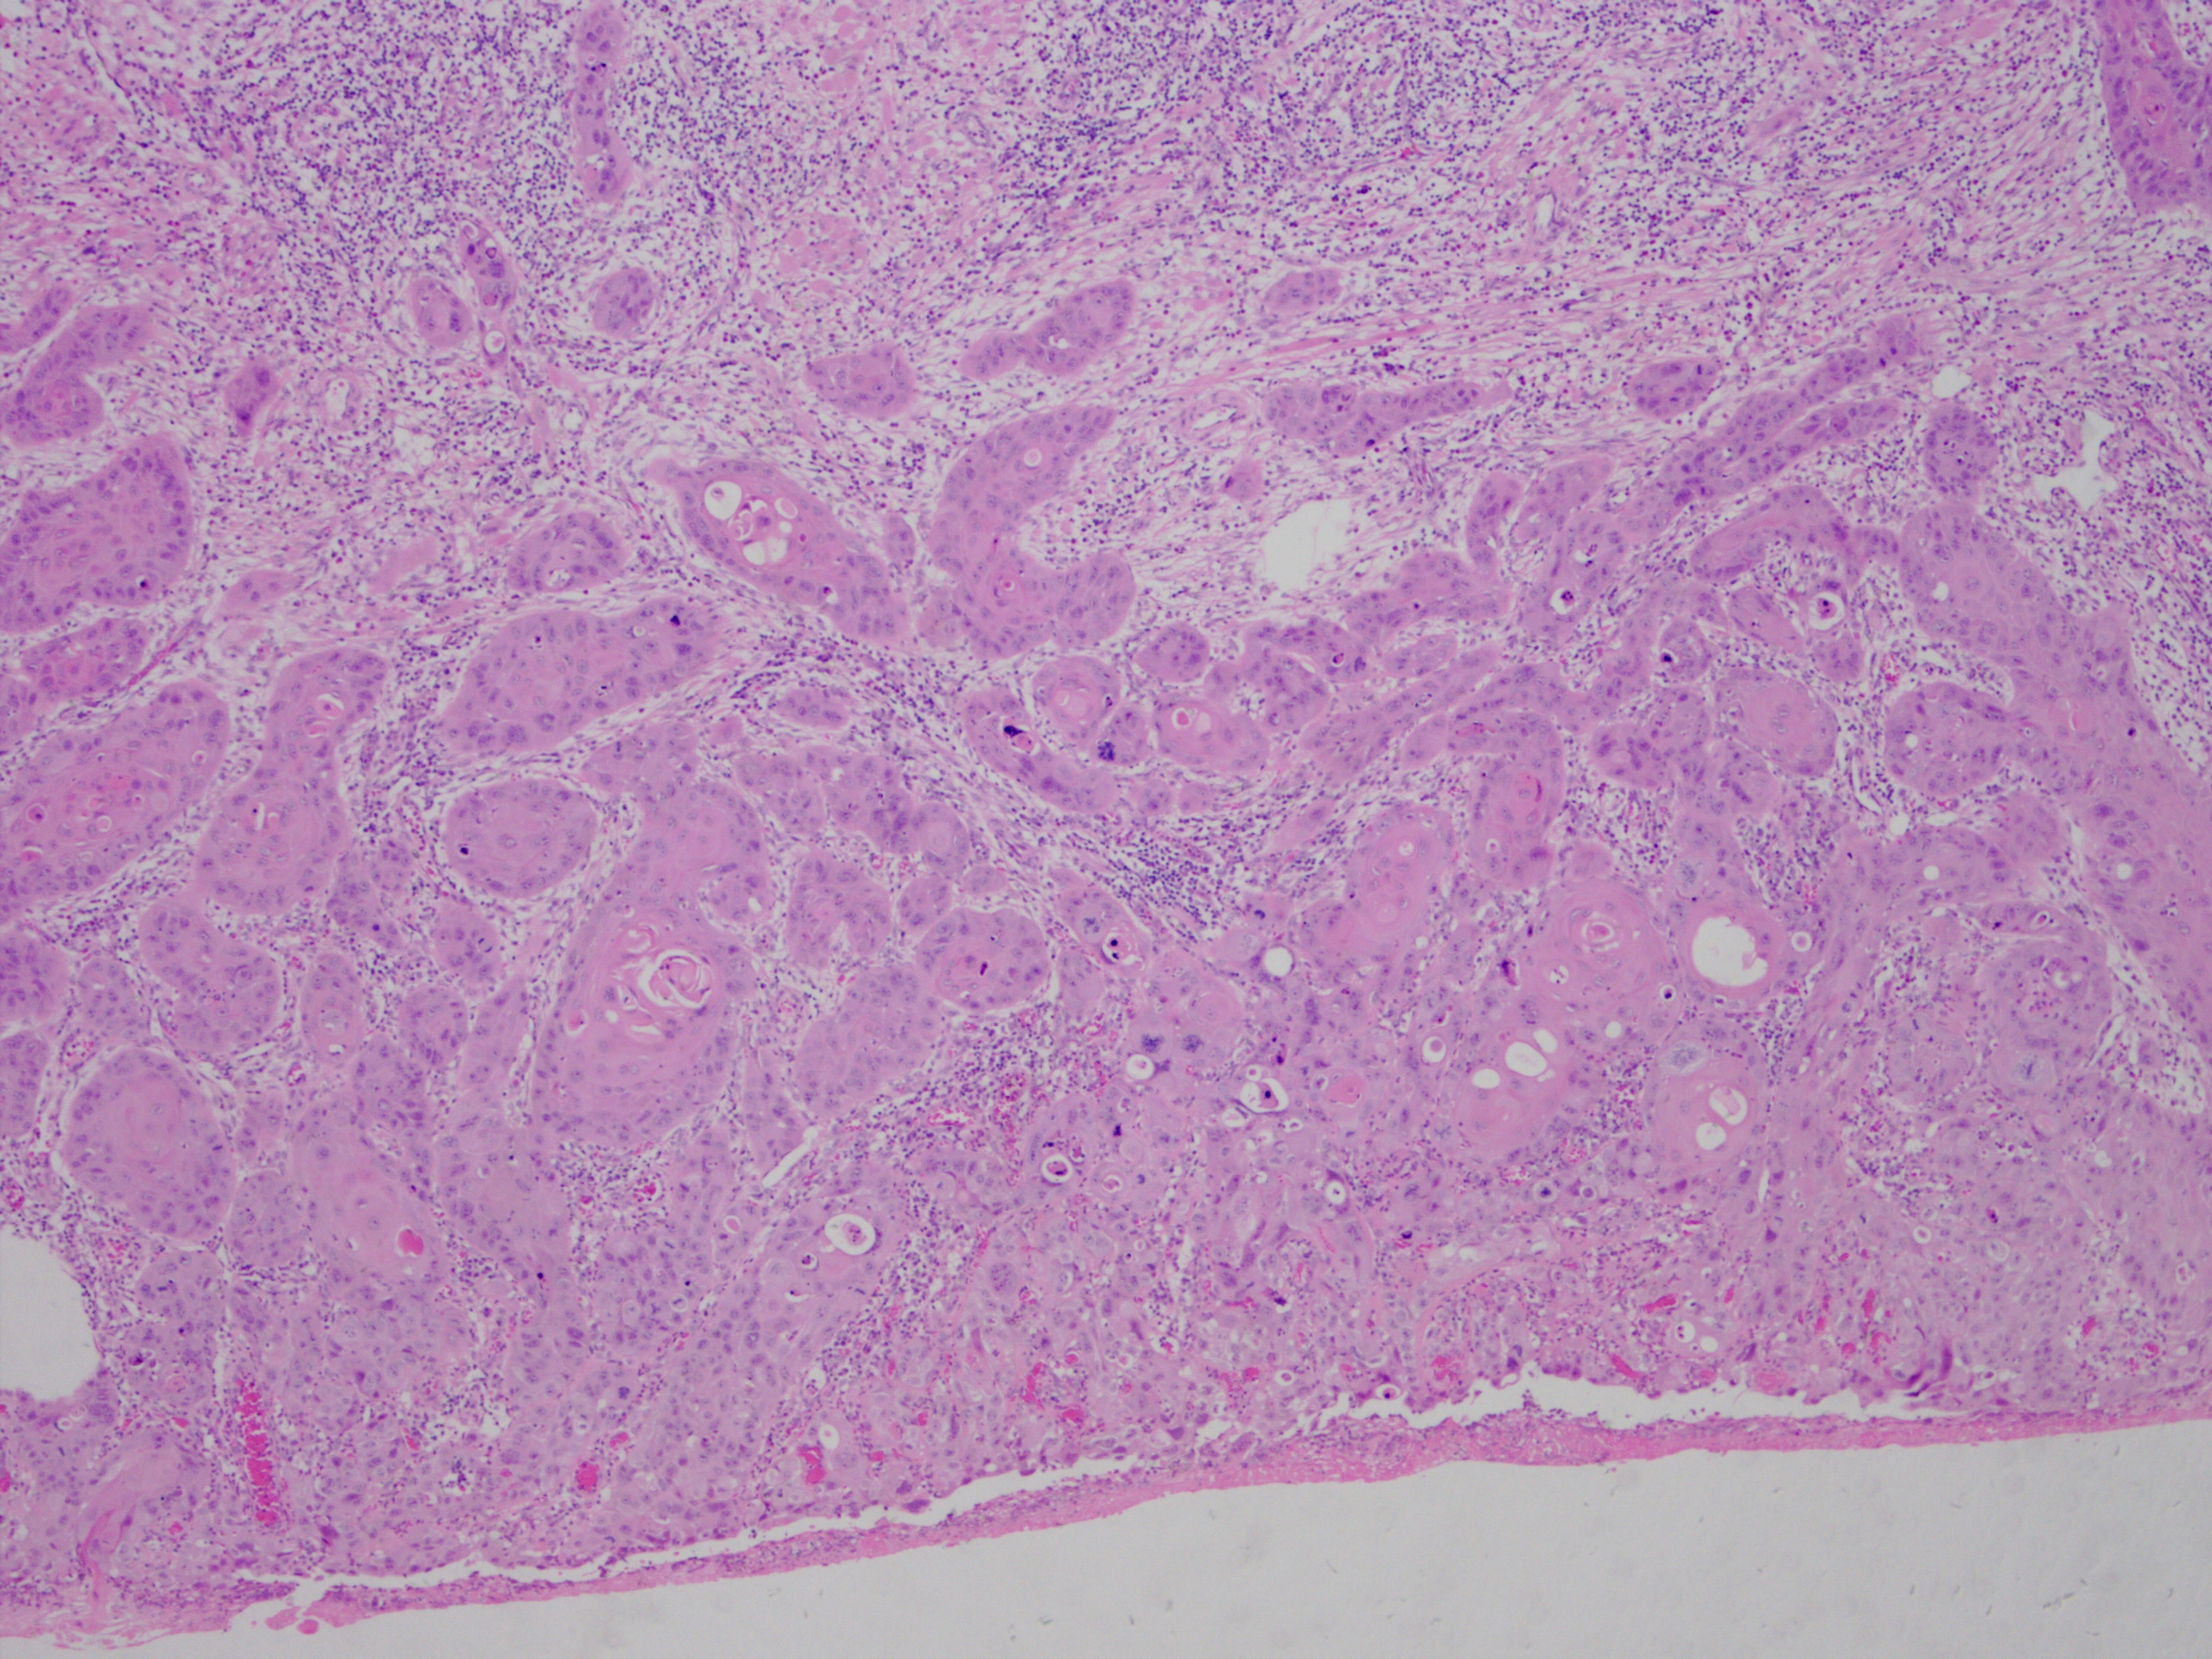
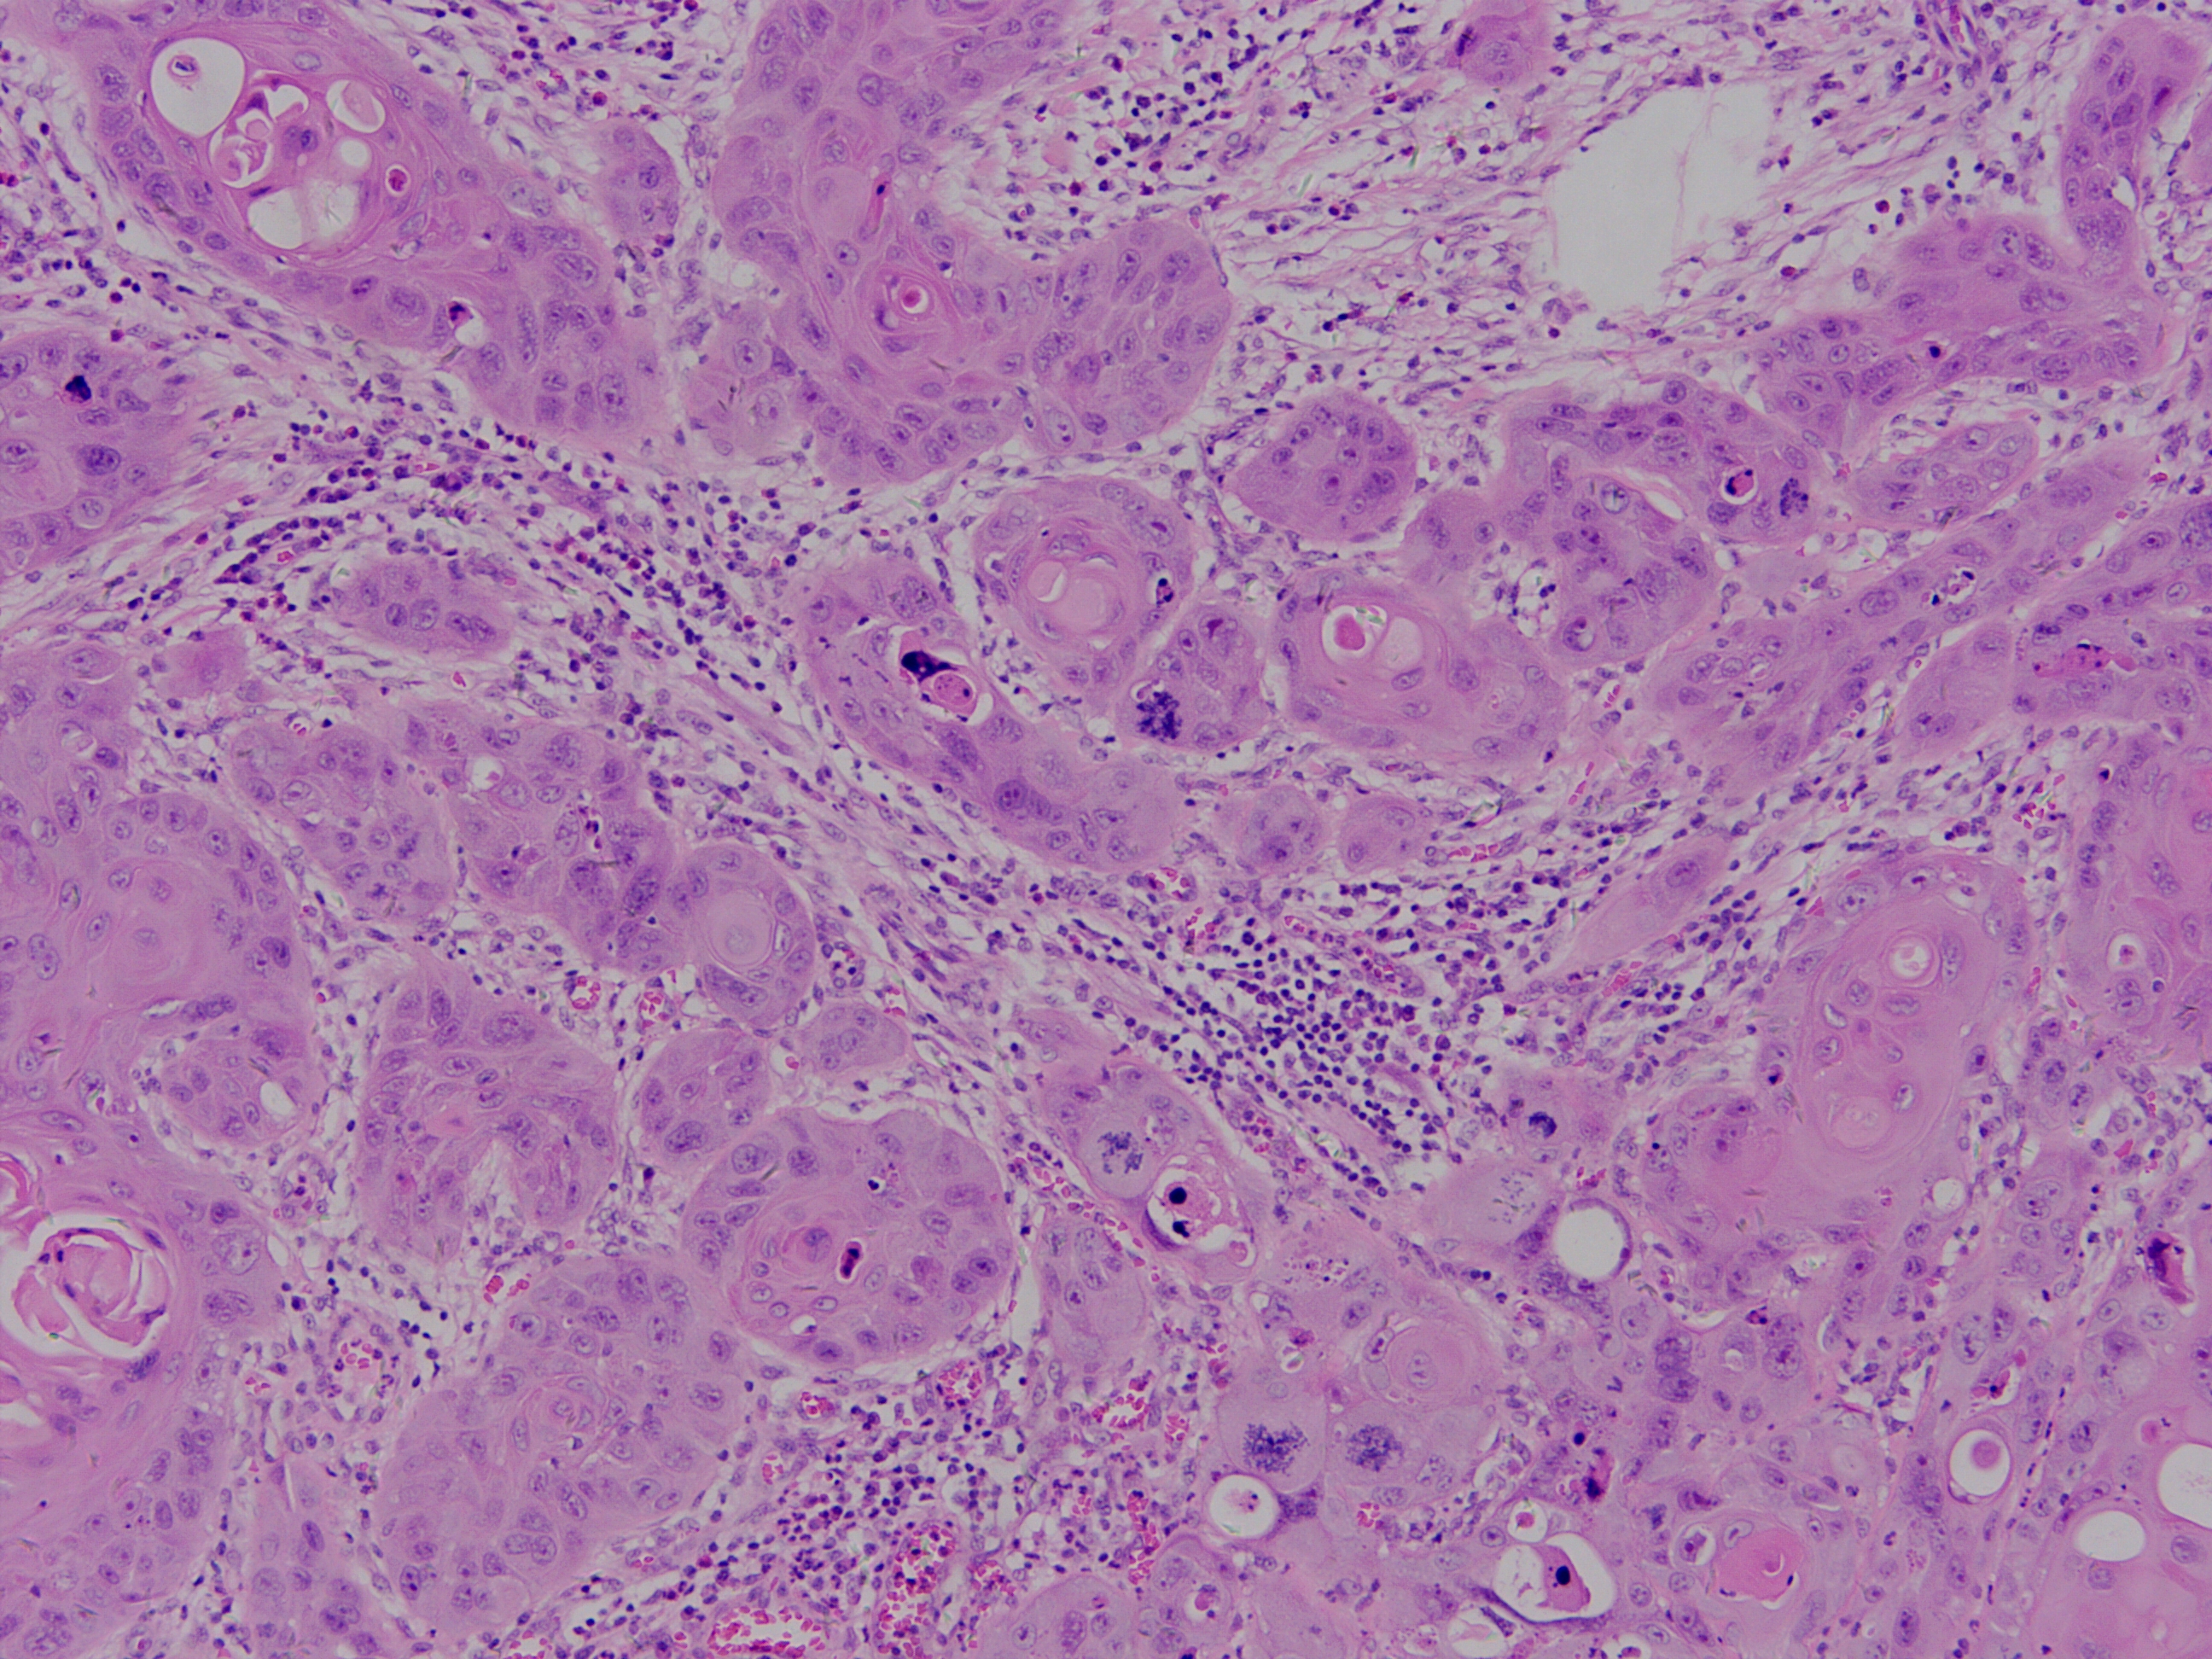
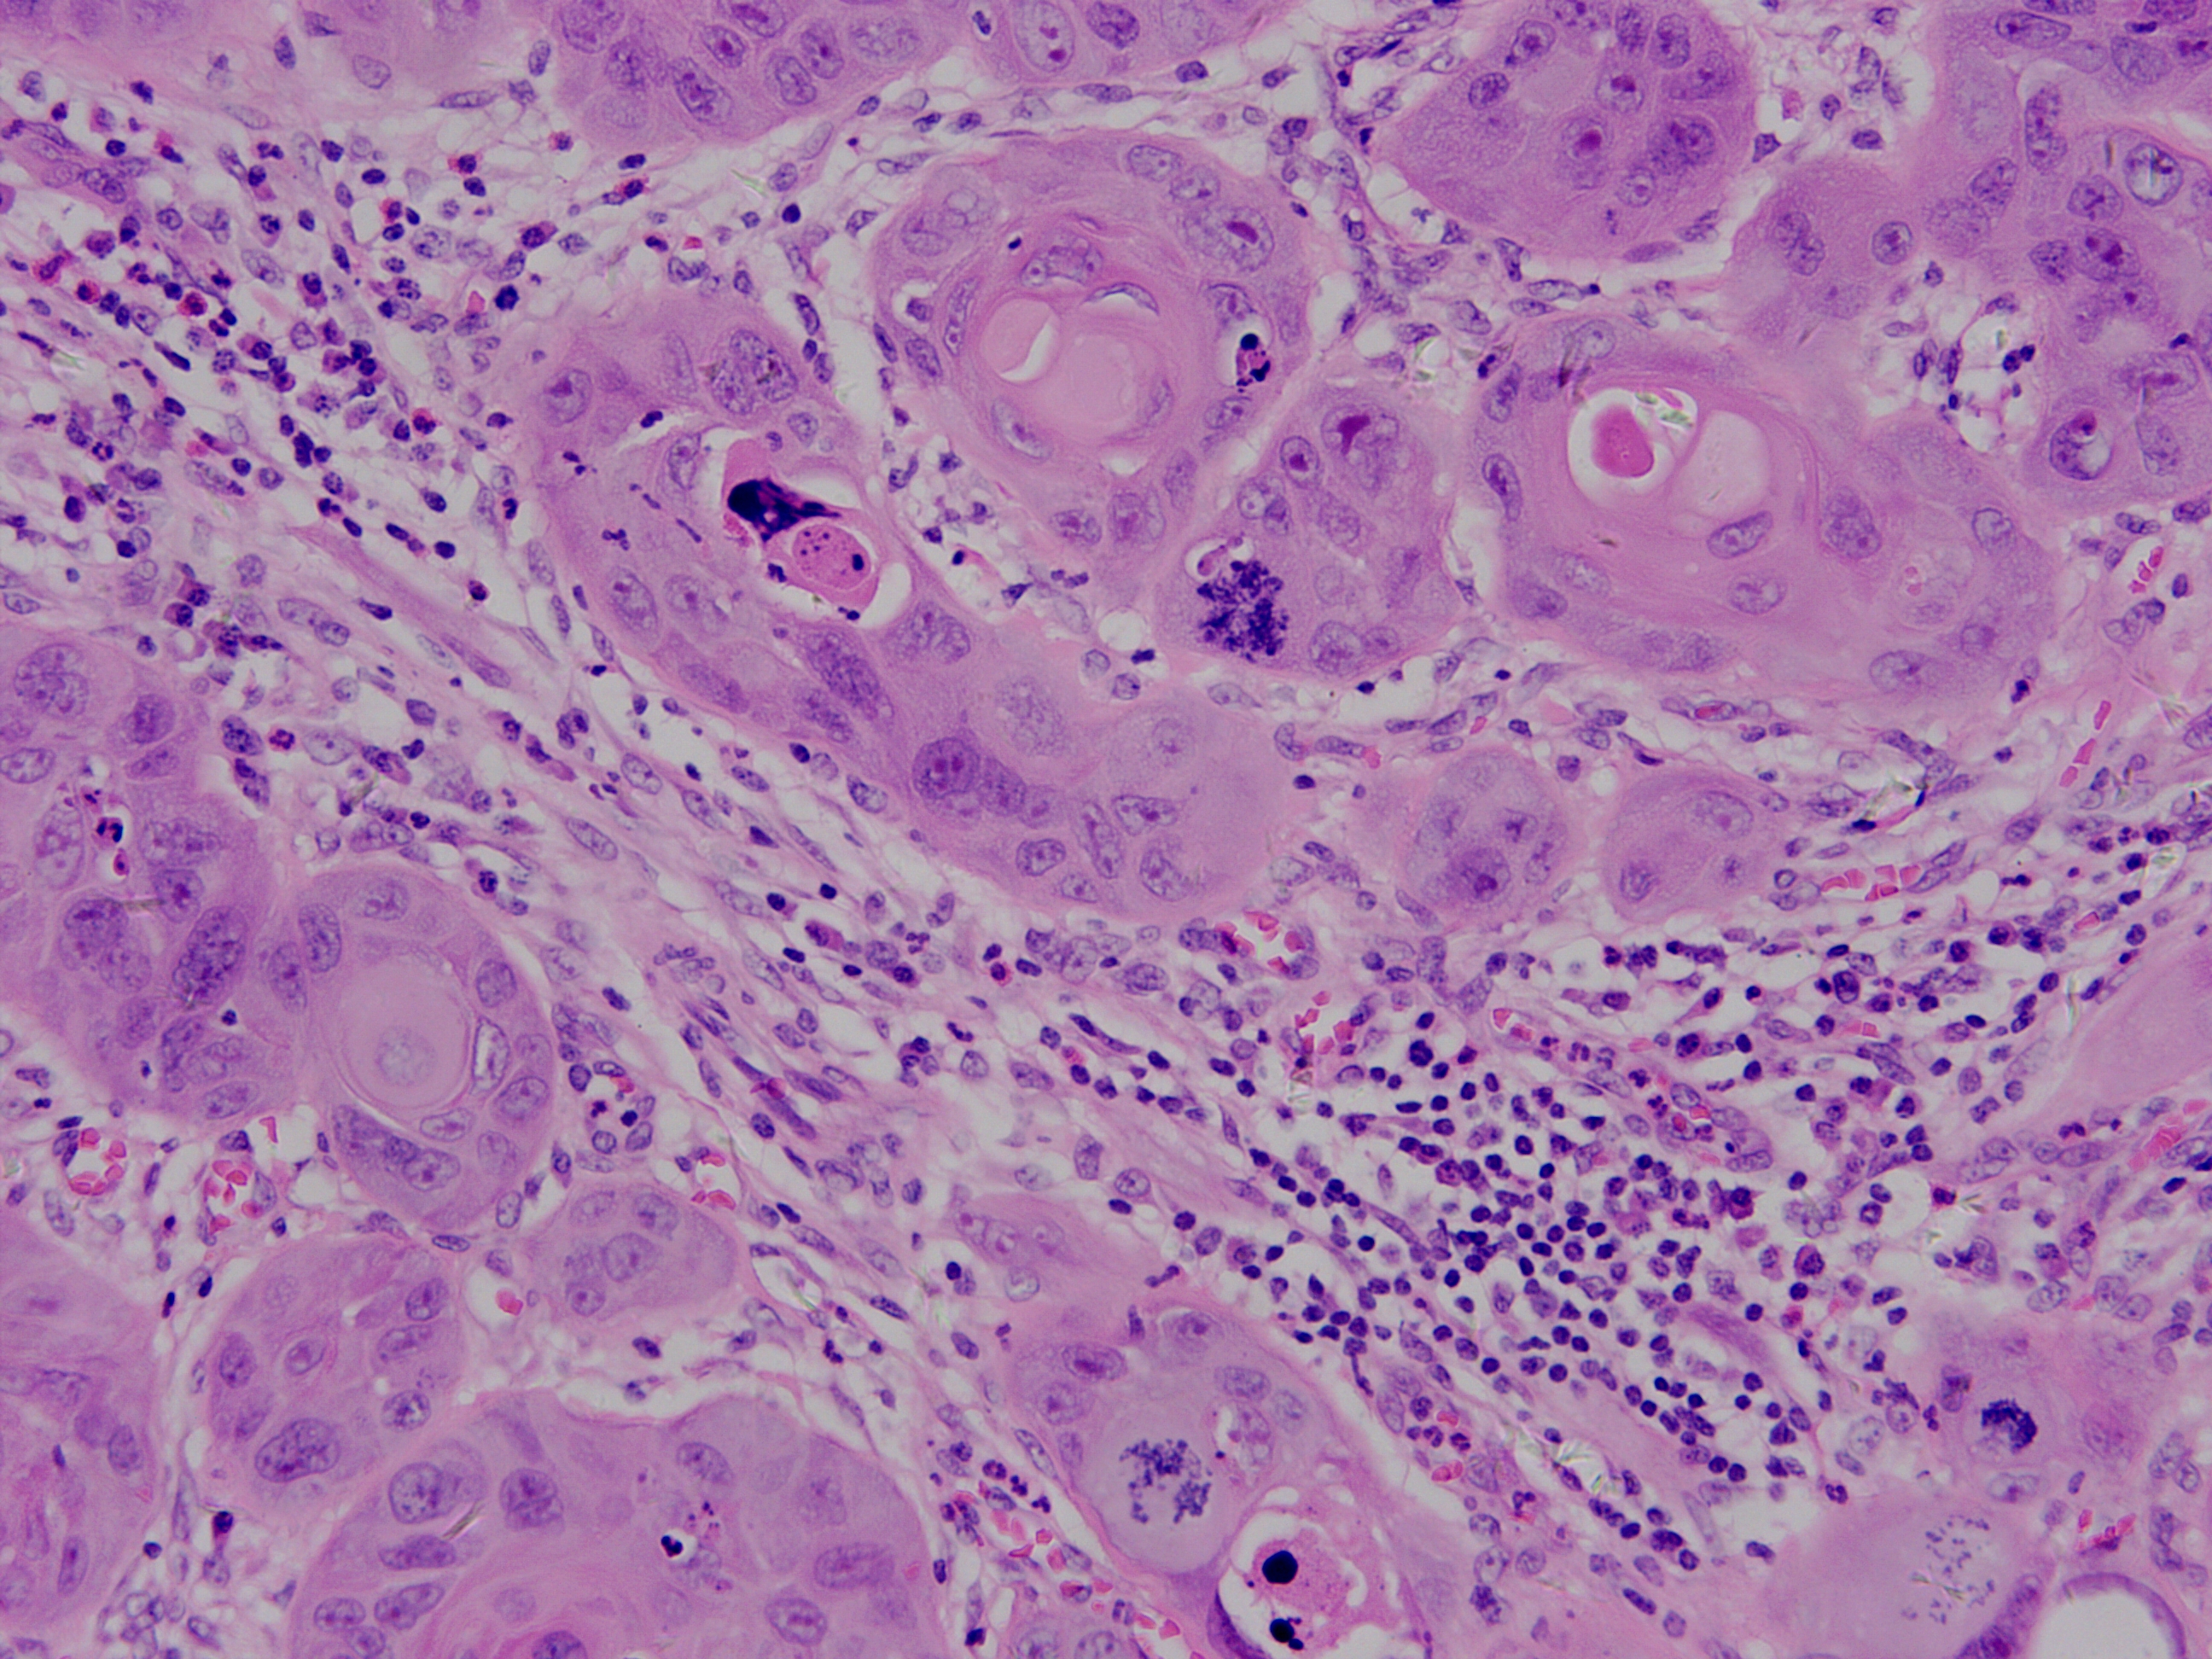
Three views of one area with objectives of 4×, 10× and 20×, in that order: a lesion removed from the tongue, stained with H&E, showing the central part of the tumor.
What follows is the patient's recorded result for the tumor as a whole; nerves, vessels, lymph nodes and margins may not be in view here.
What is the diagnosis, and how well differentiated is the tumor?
Oral squamous cell carcinoma, moderately differentiated.
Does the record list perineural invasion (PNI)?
No.
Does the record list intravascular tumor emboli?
No.
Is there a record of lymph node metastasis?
No, none was recorded.
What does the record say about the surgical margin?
Clear of tumor.